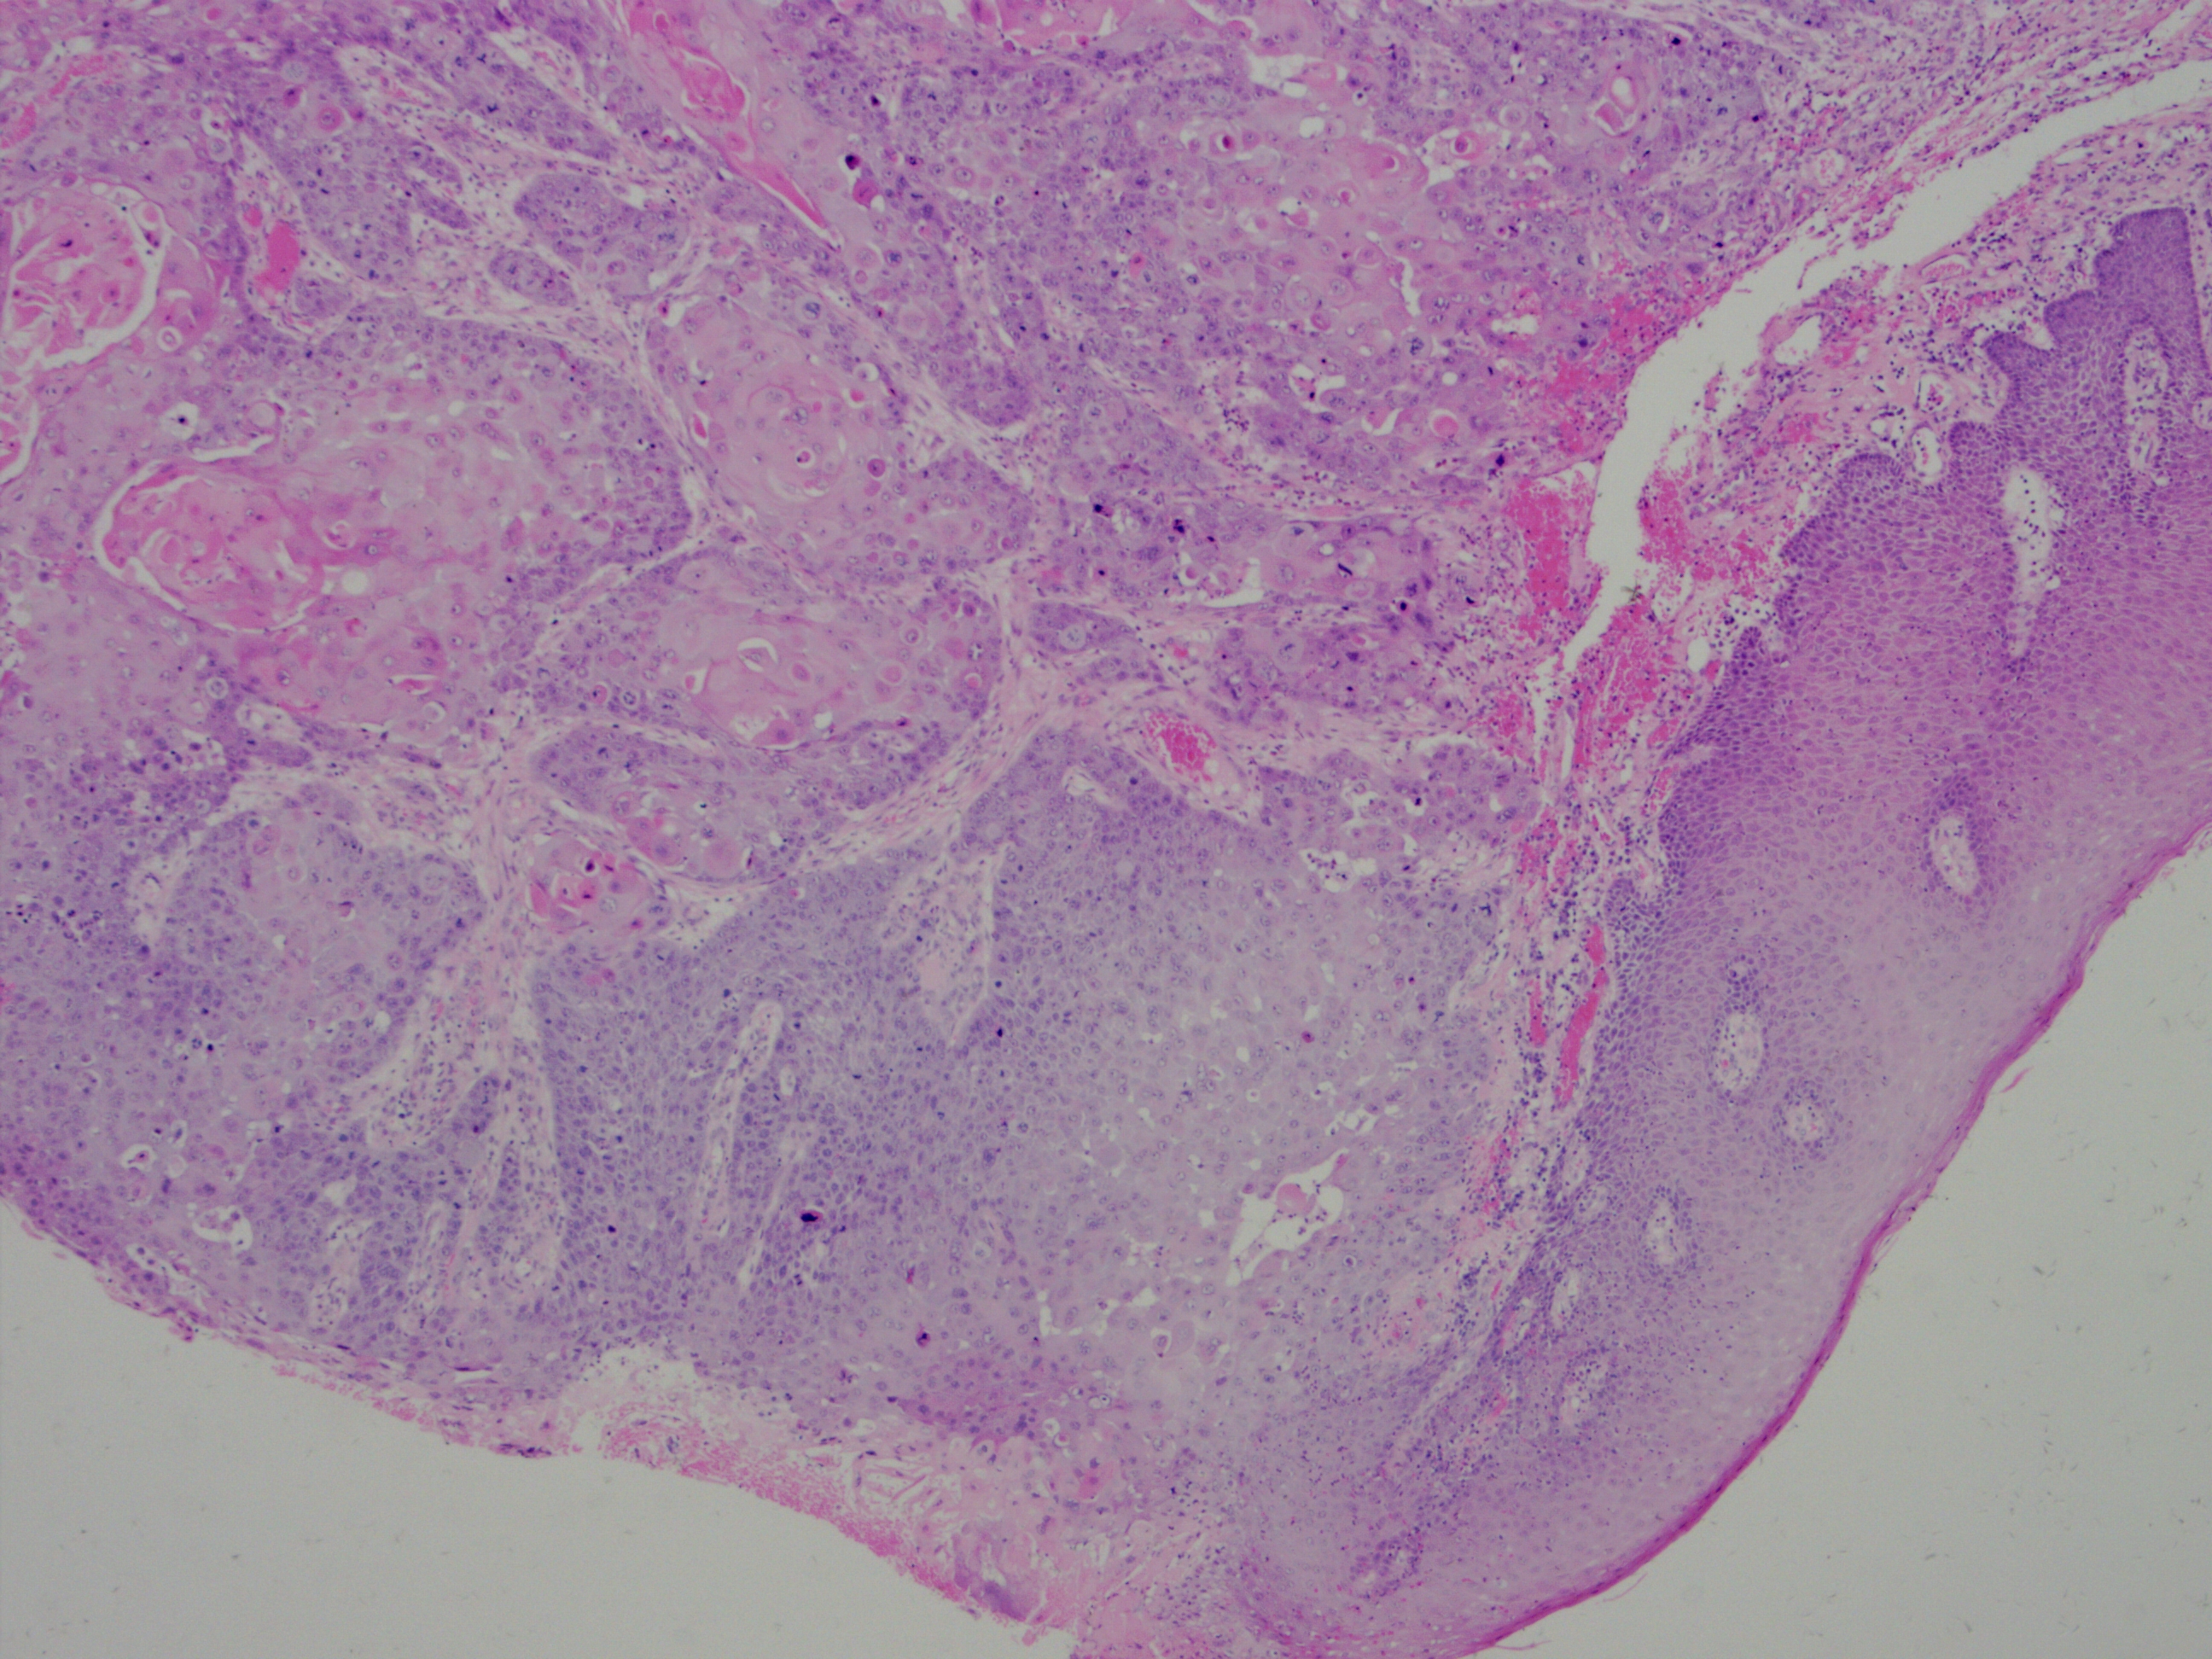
Above: total magnification 40×.
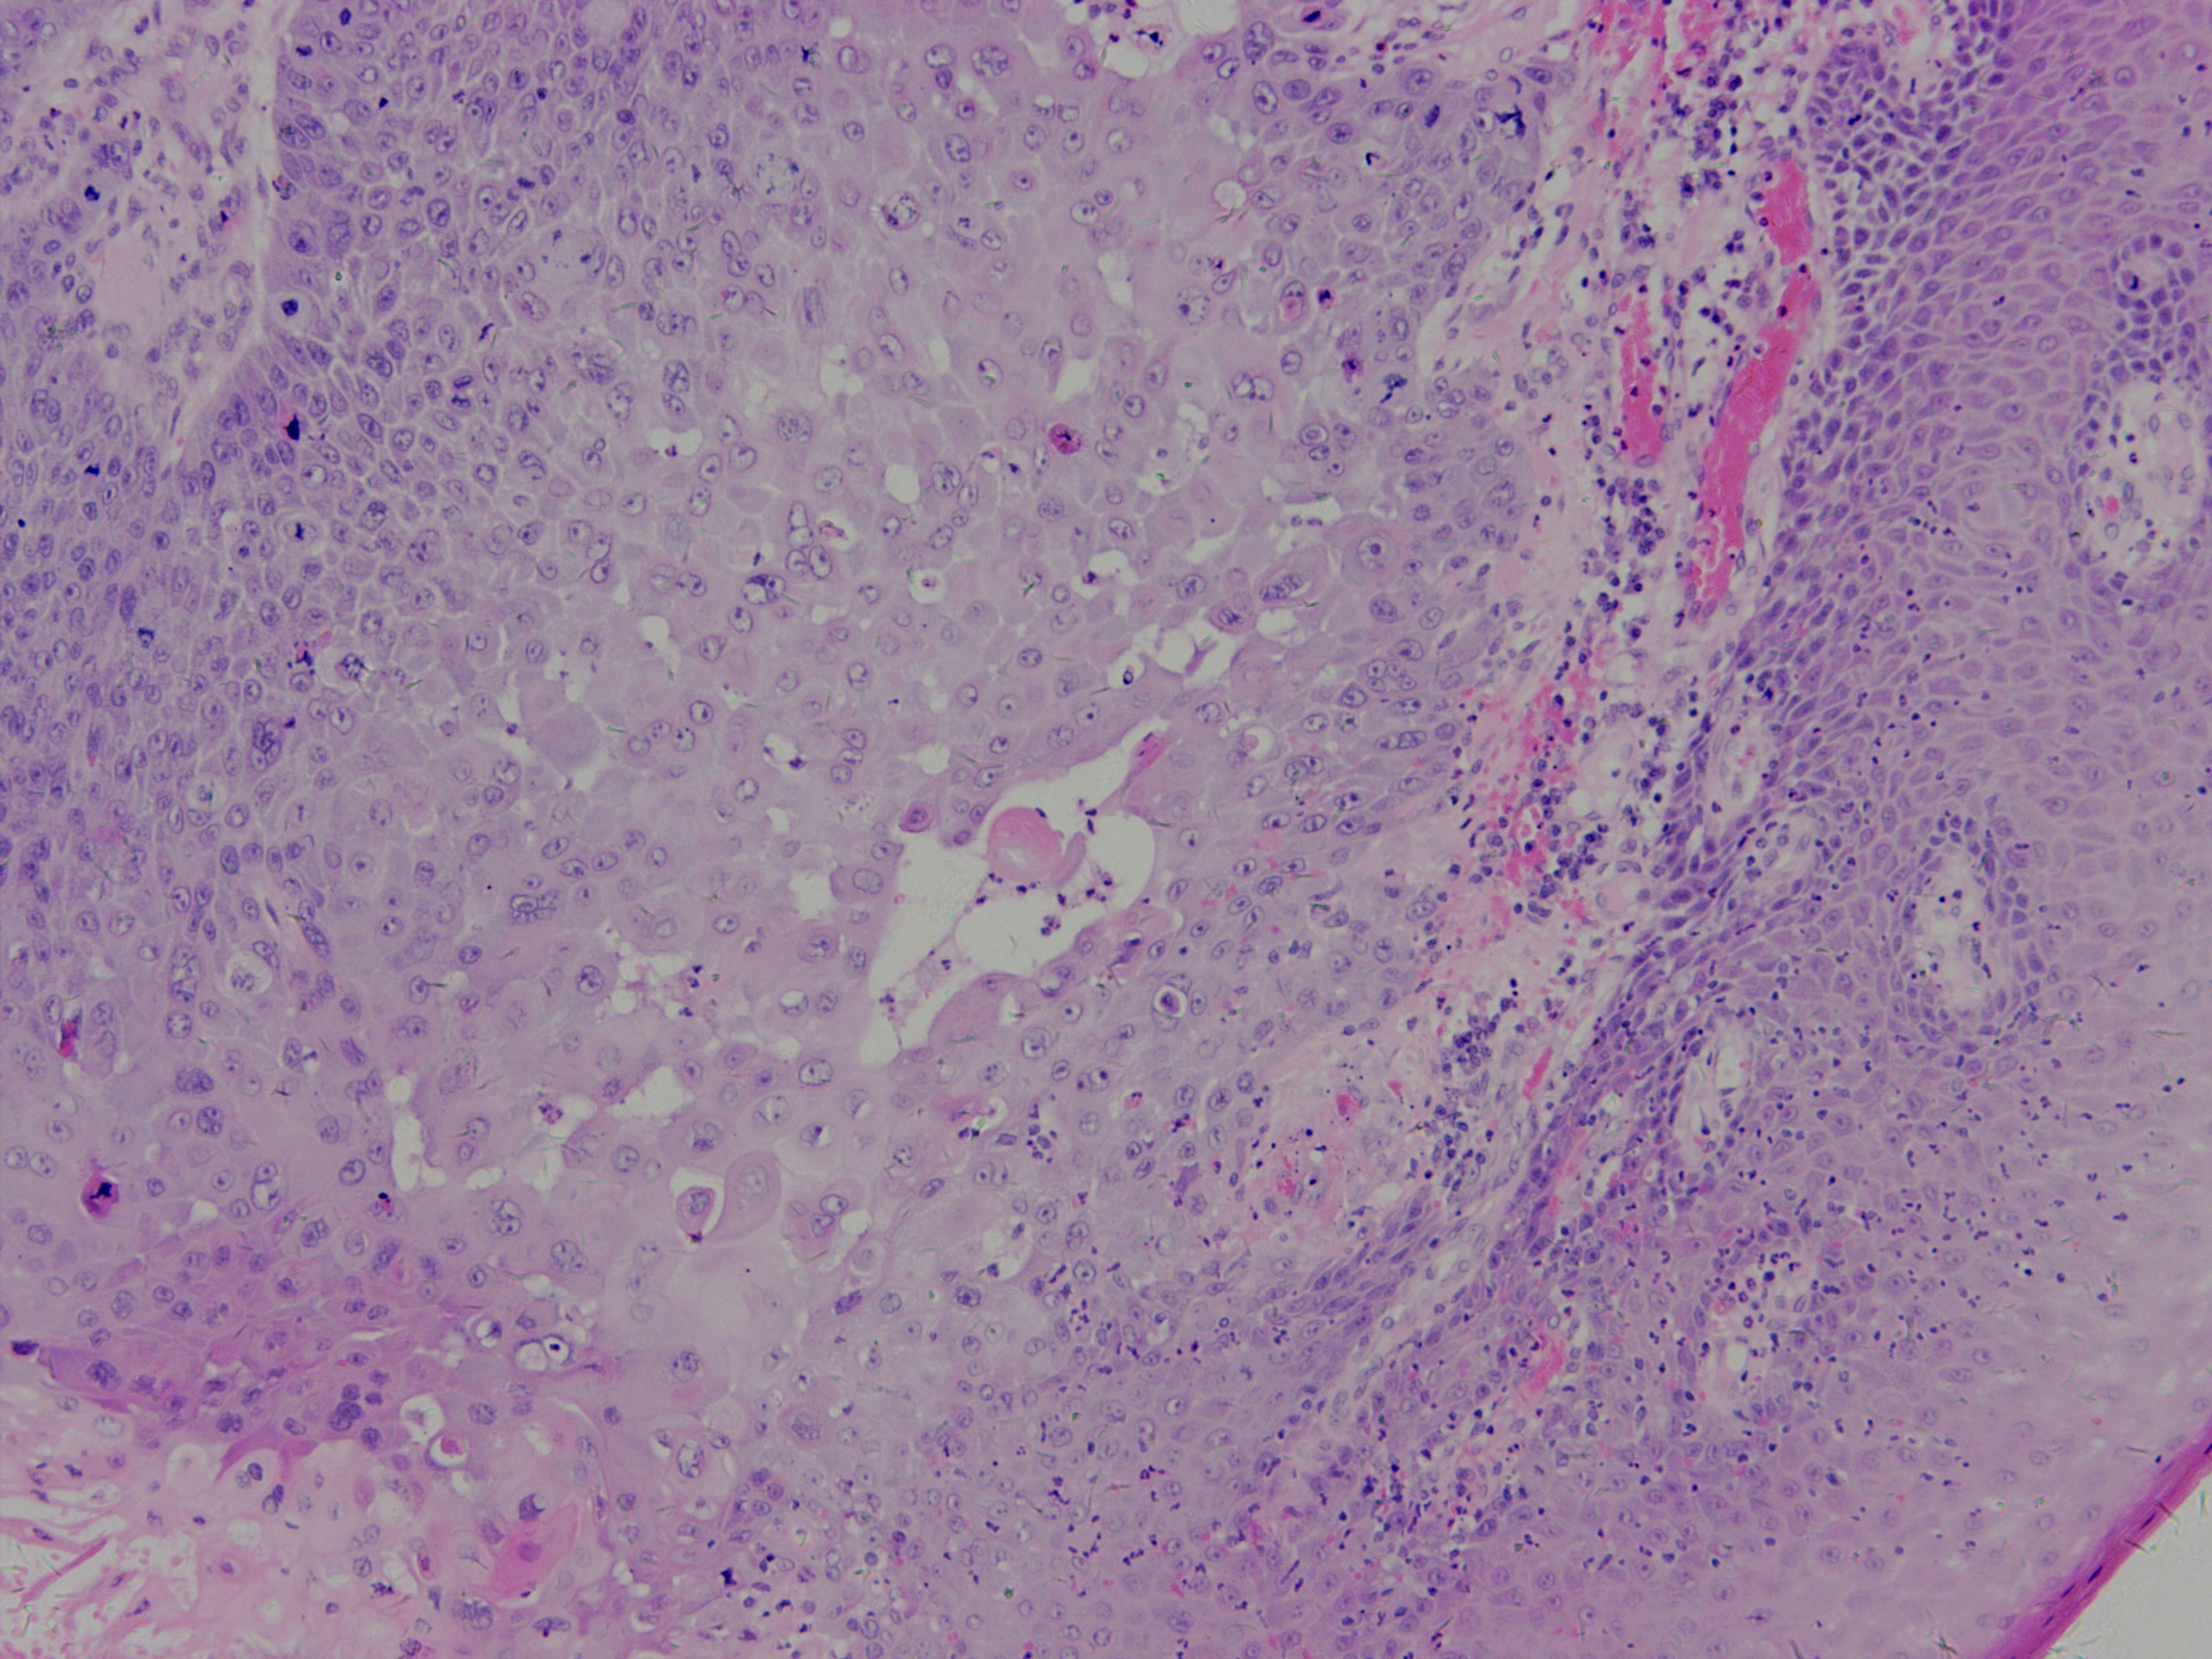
Above: total magnification 100×.
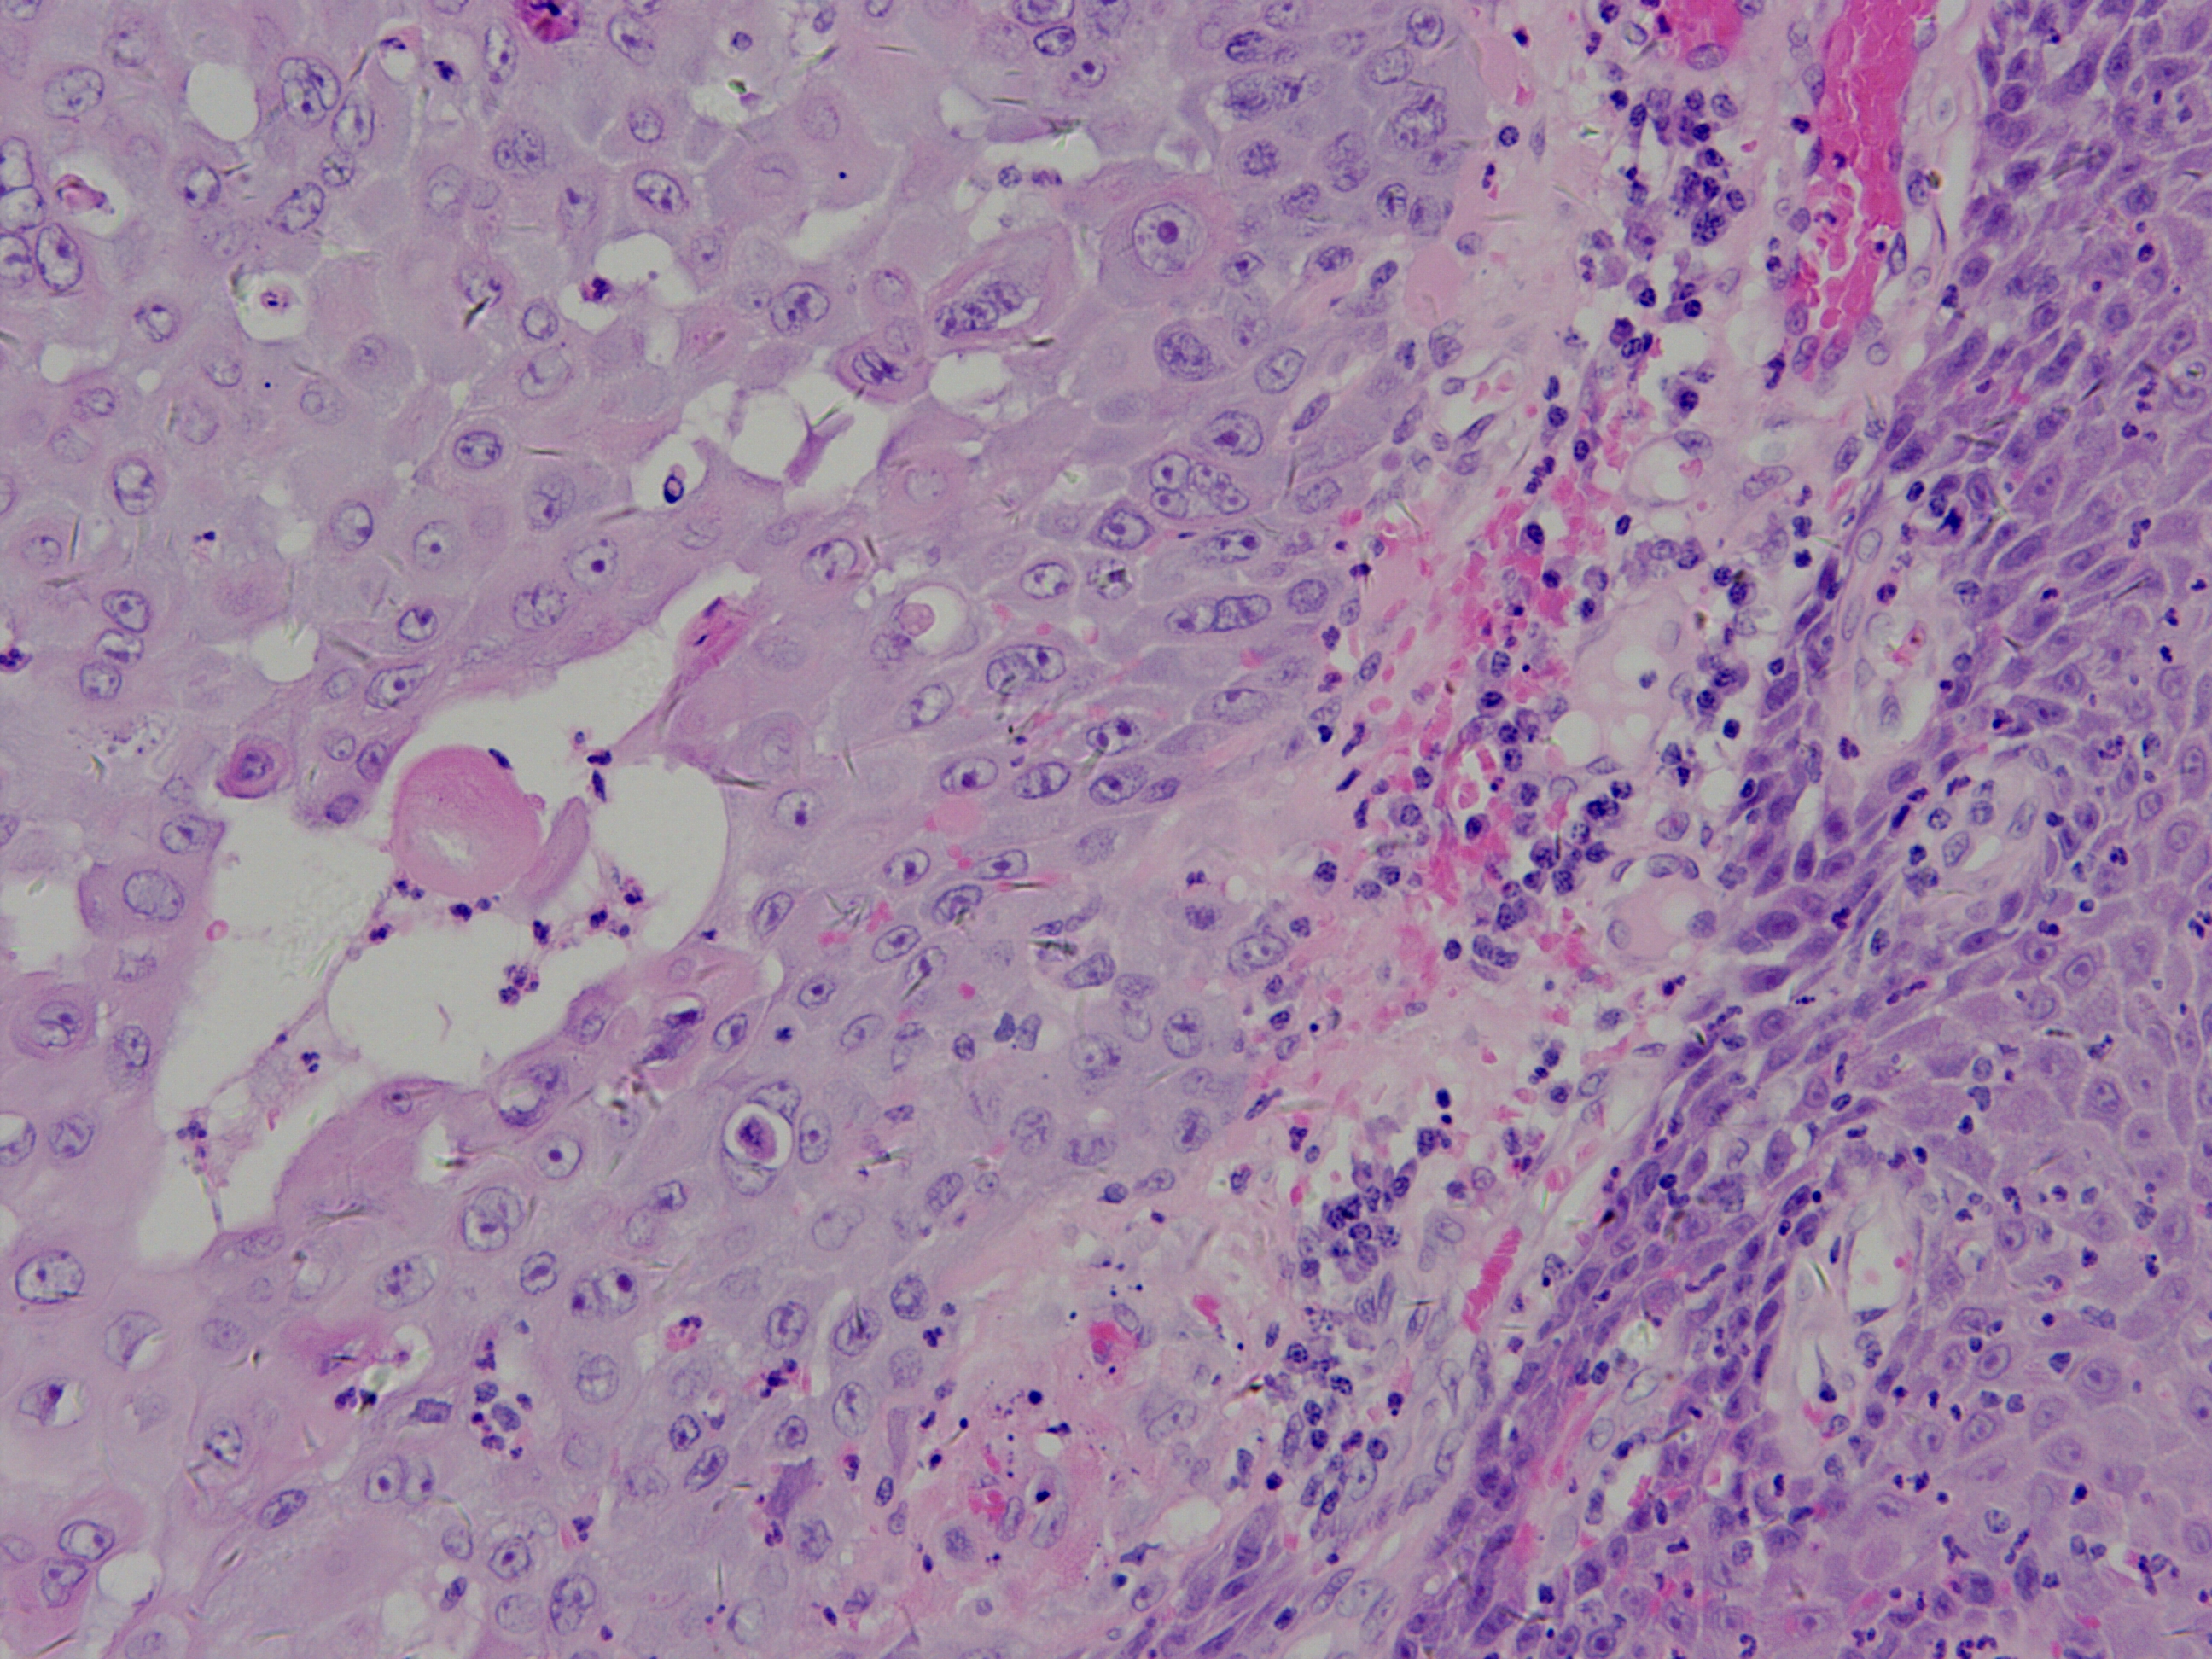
Above: total magnification 200×.
Paraffin section from the tongue, H&E: three views of one area from the lesion.
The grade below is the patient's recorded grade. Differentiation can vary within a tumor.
Diagnosis: oral squamous cell carcinoma
Tumor differentiation: moderately differentiated